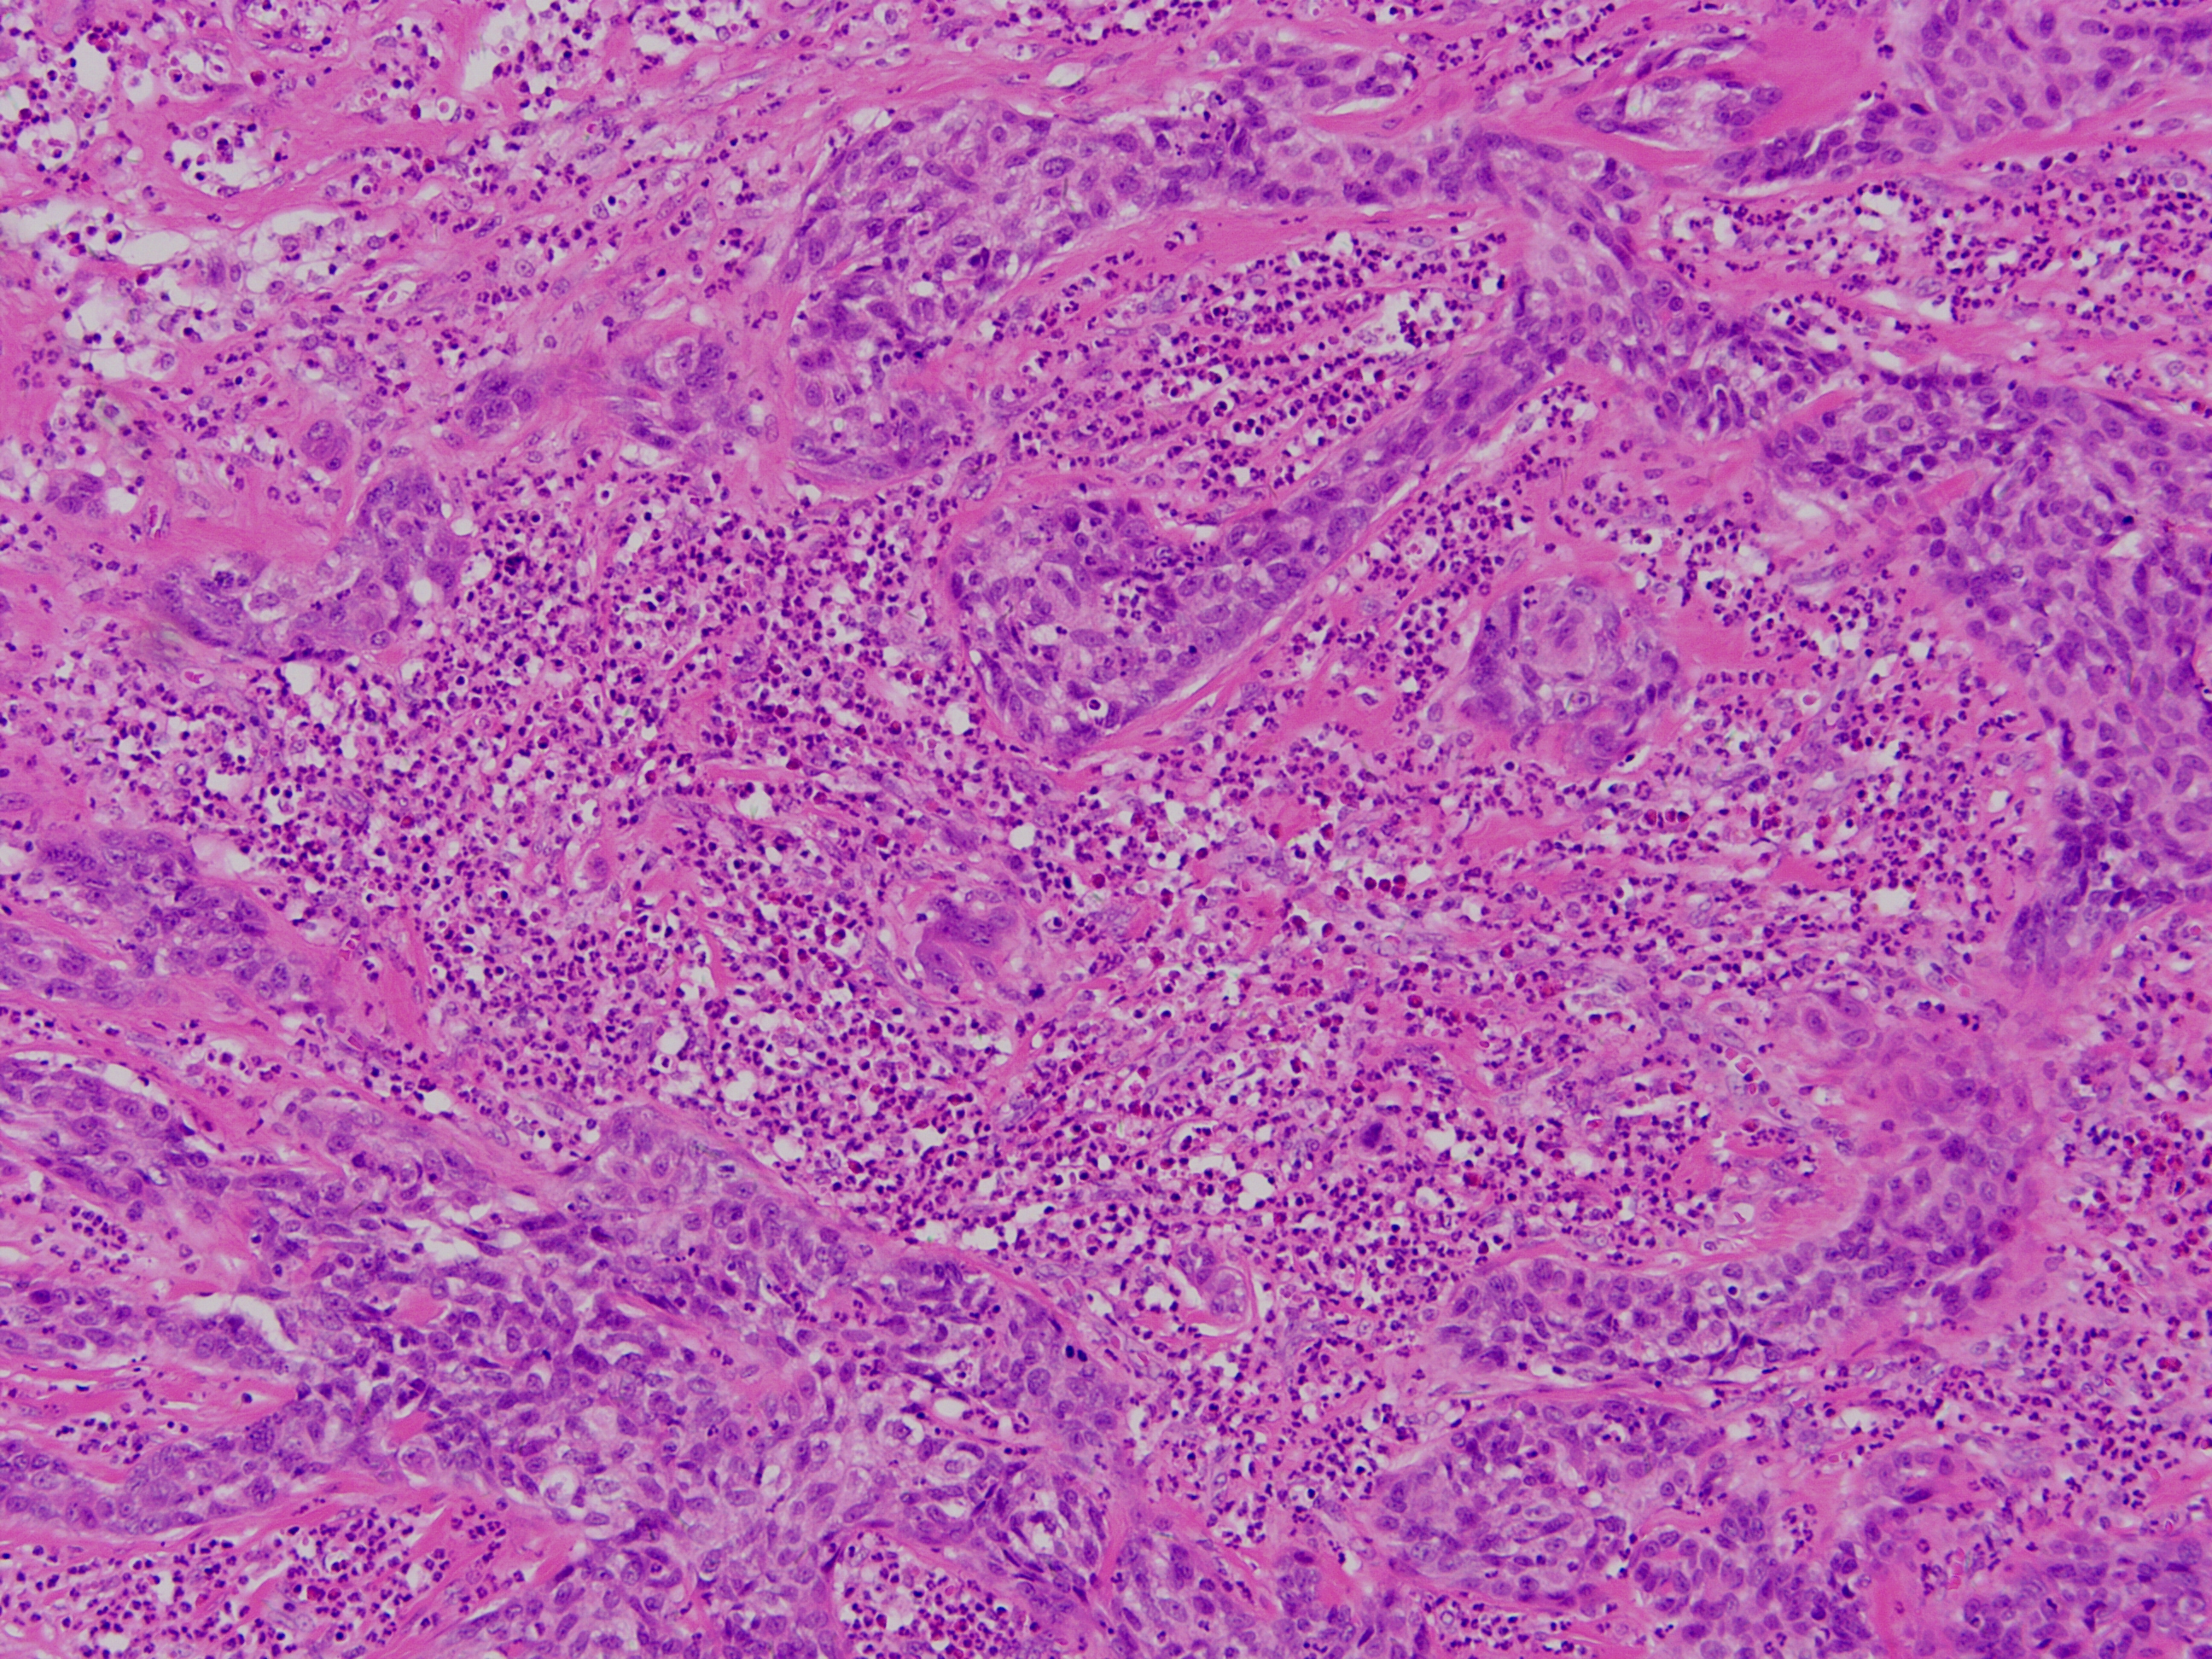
(H&E, ×100)
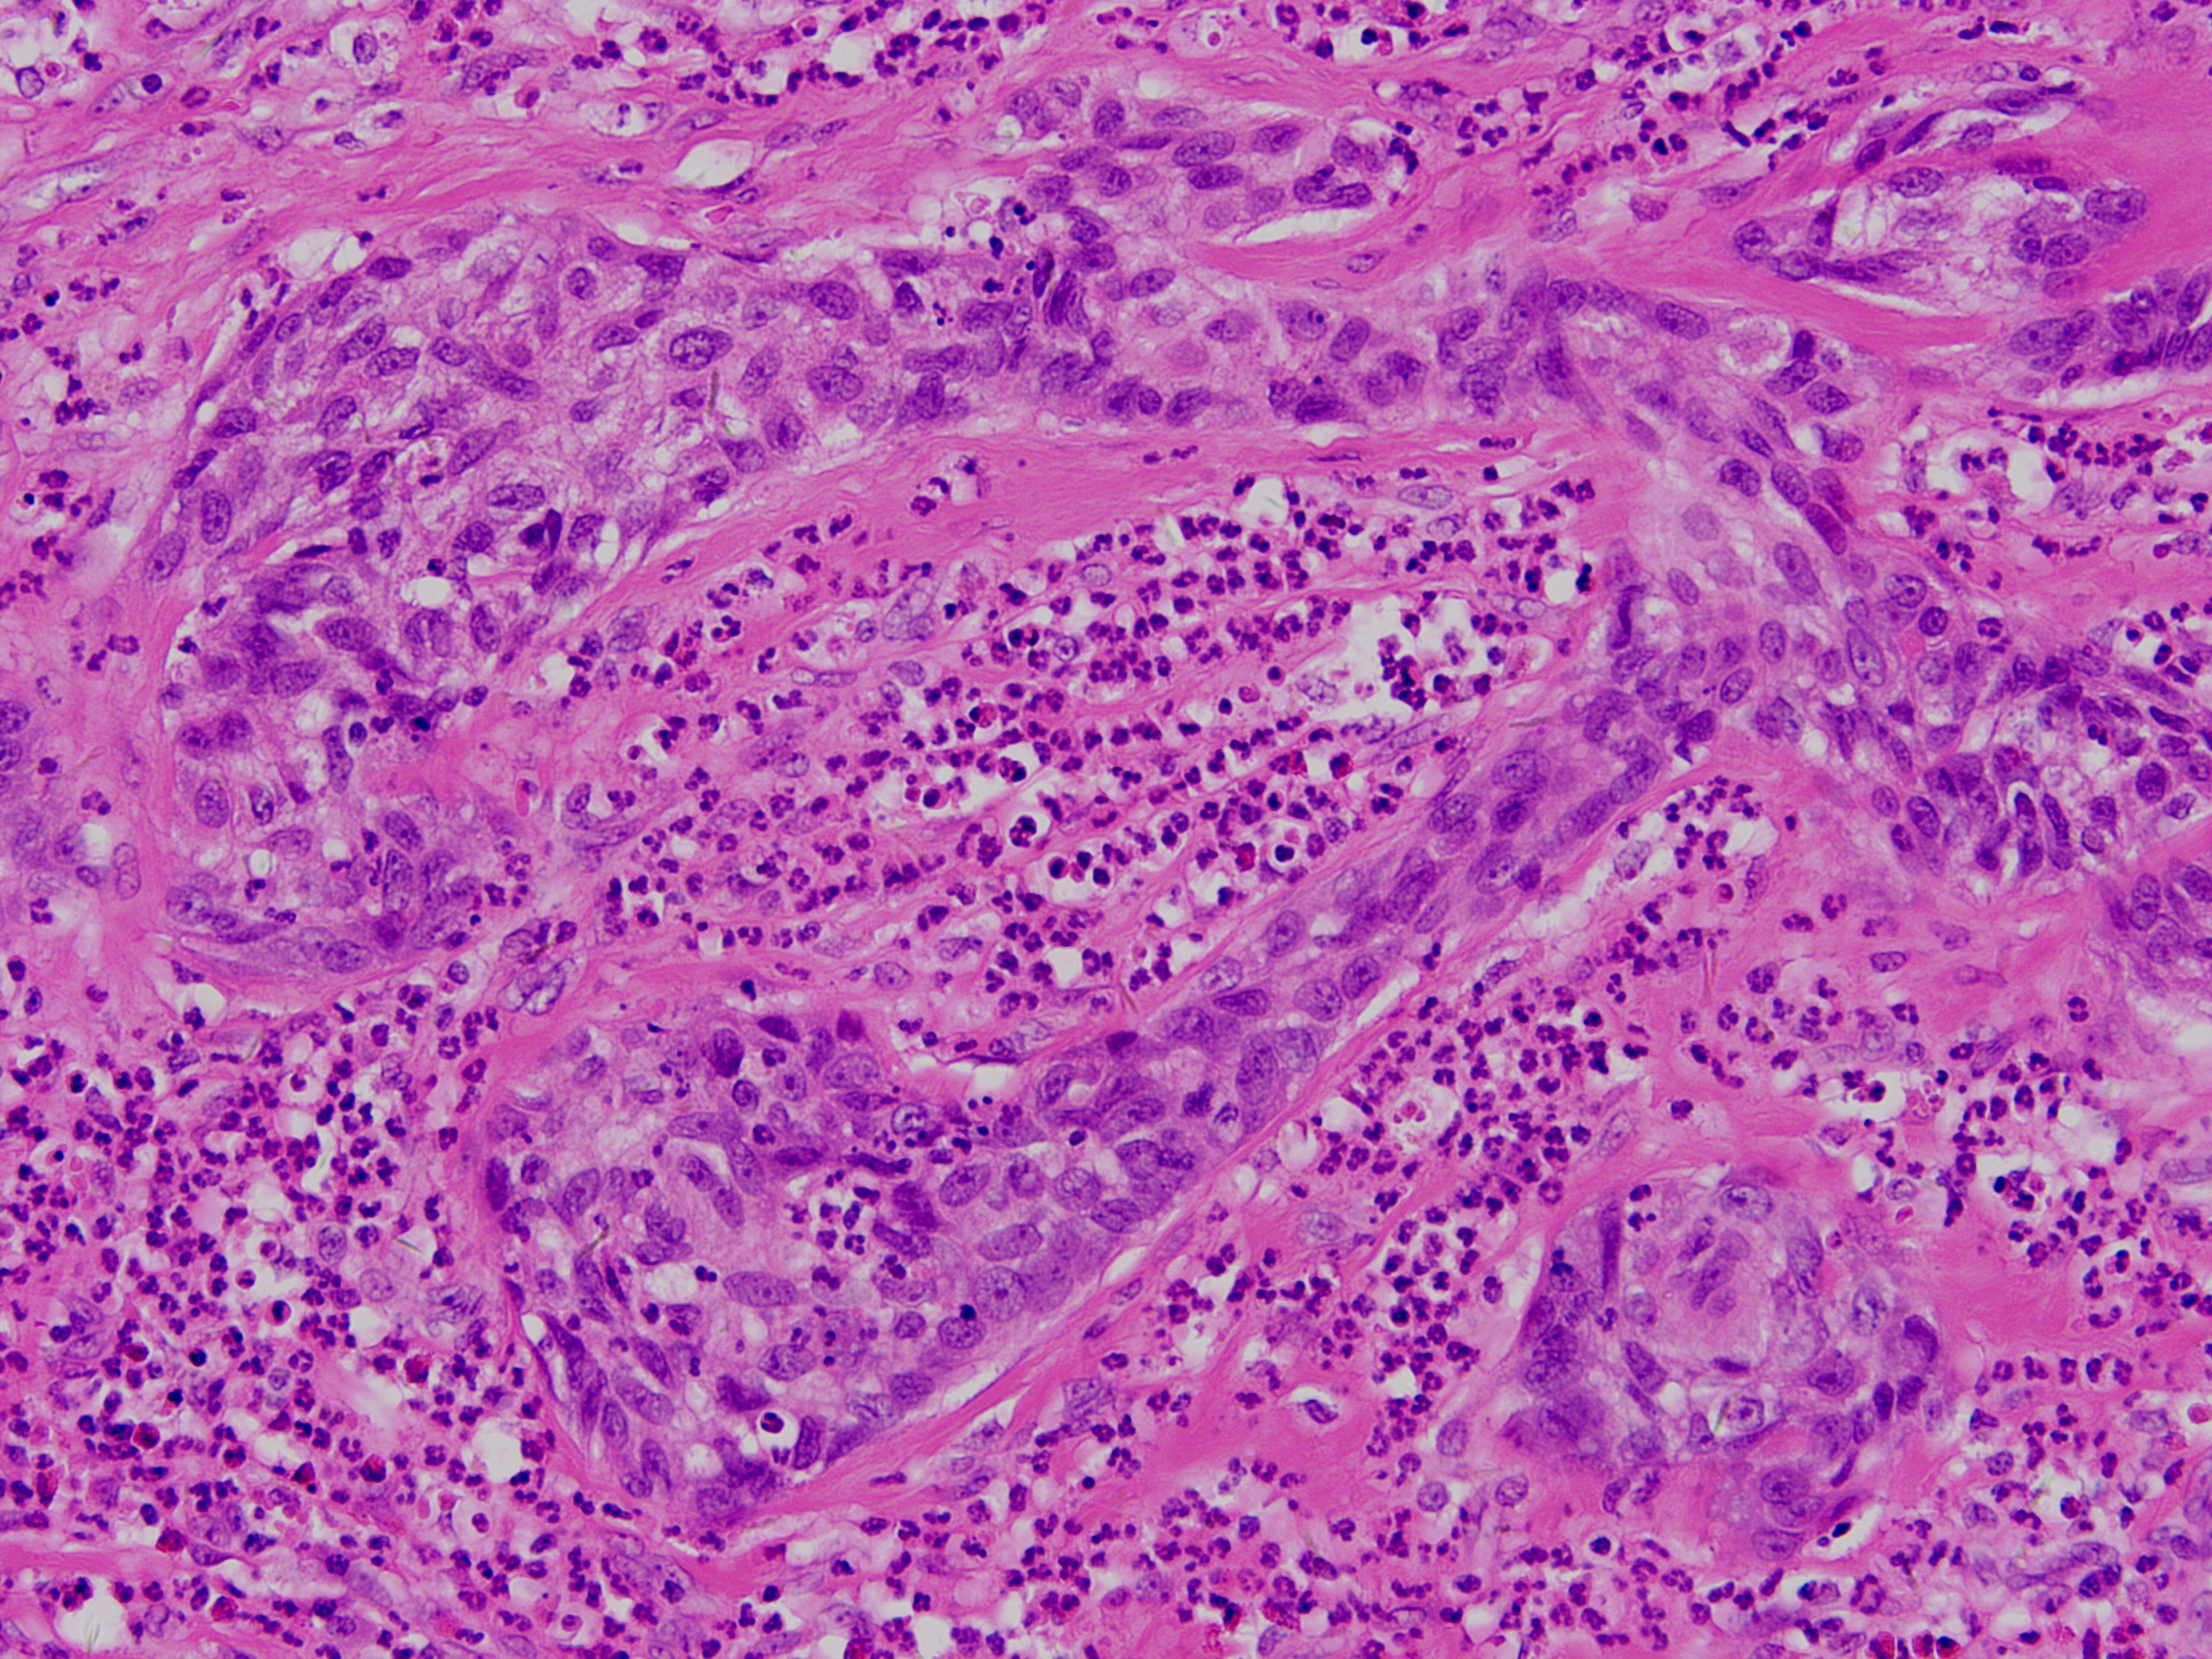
(H&E, ×200)
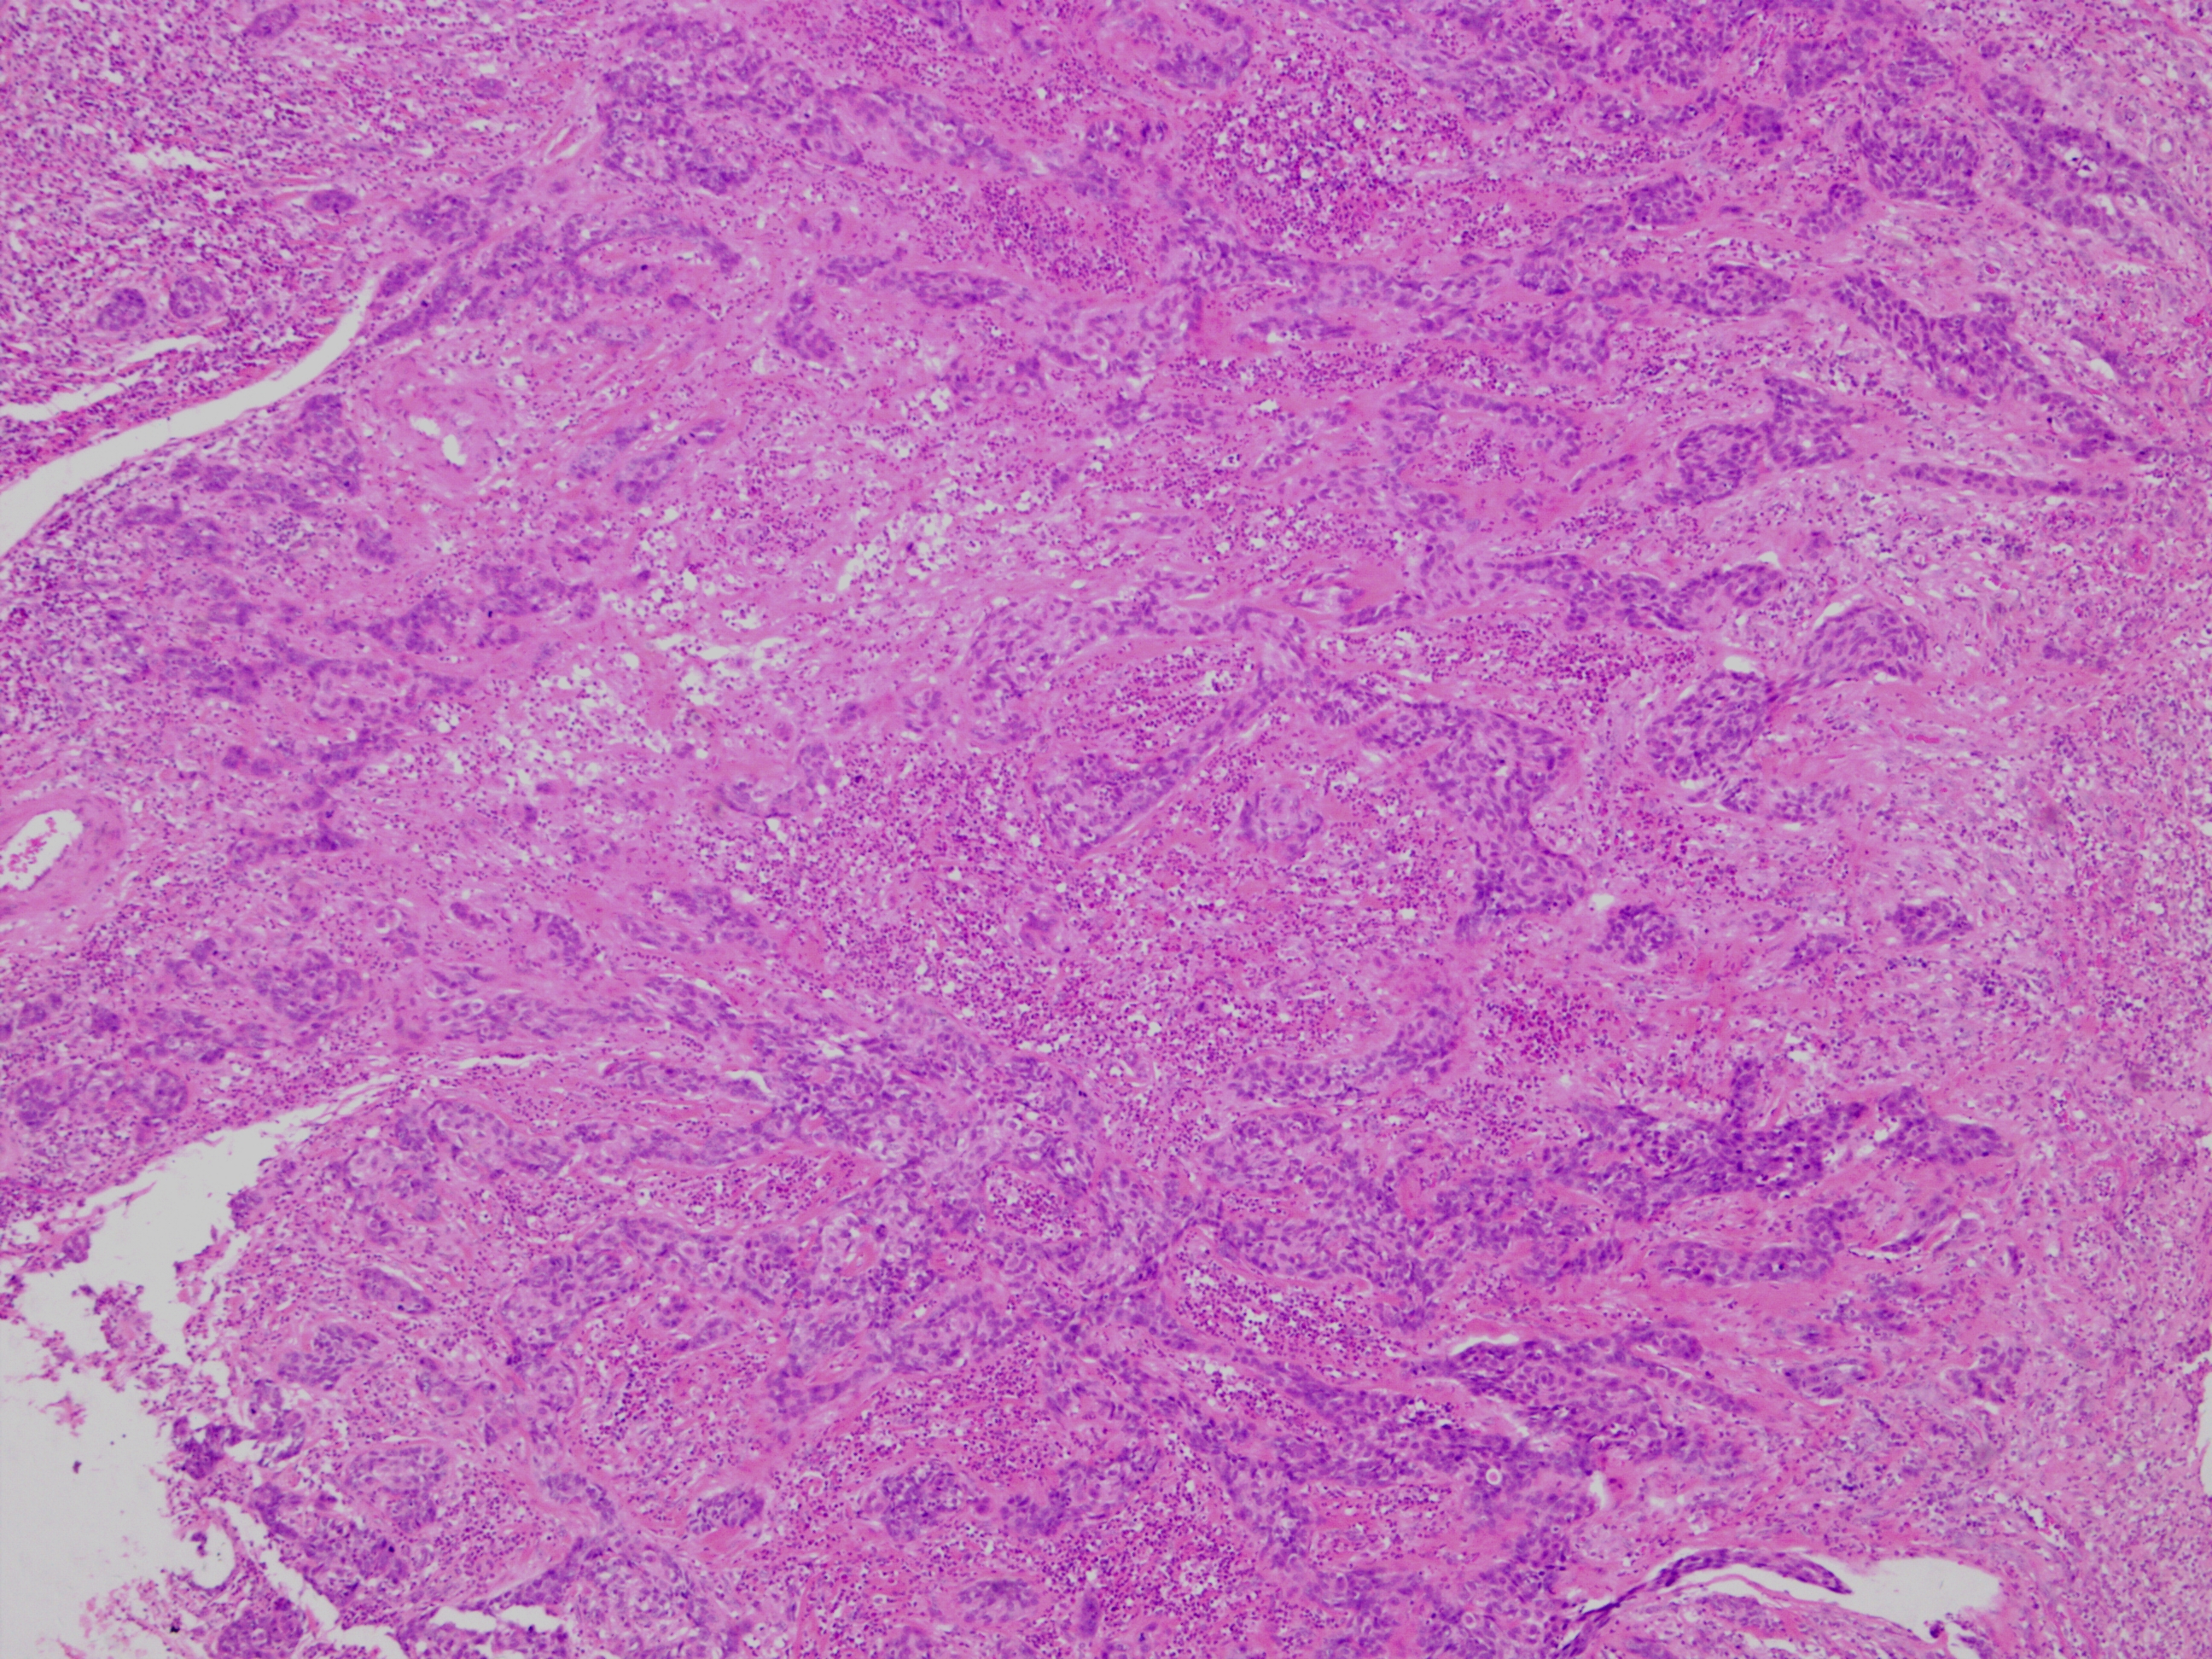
(H&E, ×40)
Light microscopy, hematoxylin and eosin stain, tissue from the oropharynx or palate. In view is the tumor core.
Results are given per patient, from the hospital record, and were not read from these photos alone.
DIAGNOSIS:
Poorly differentiated squamous cell carcinoma.
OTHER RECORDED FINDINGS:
The record does not list perineural invasion, intravascular tumor emboli or lymph node metastasis. The record gives the surgical margin as clear of tumor.